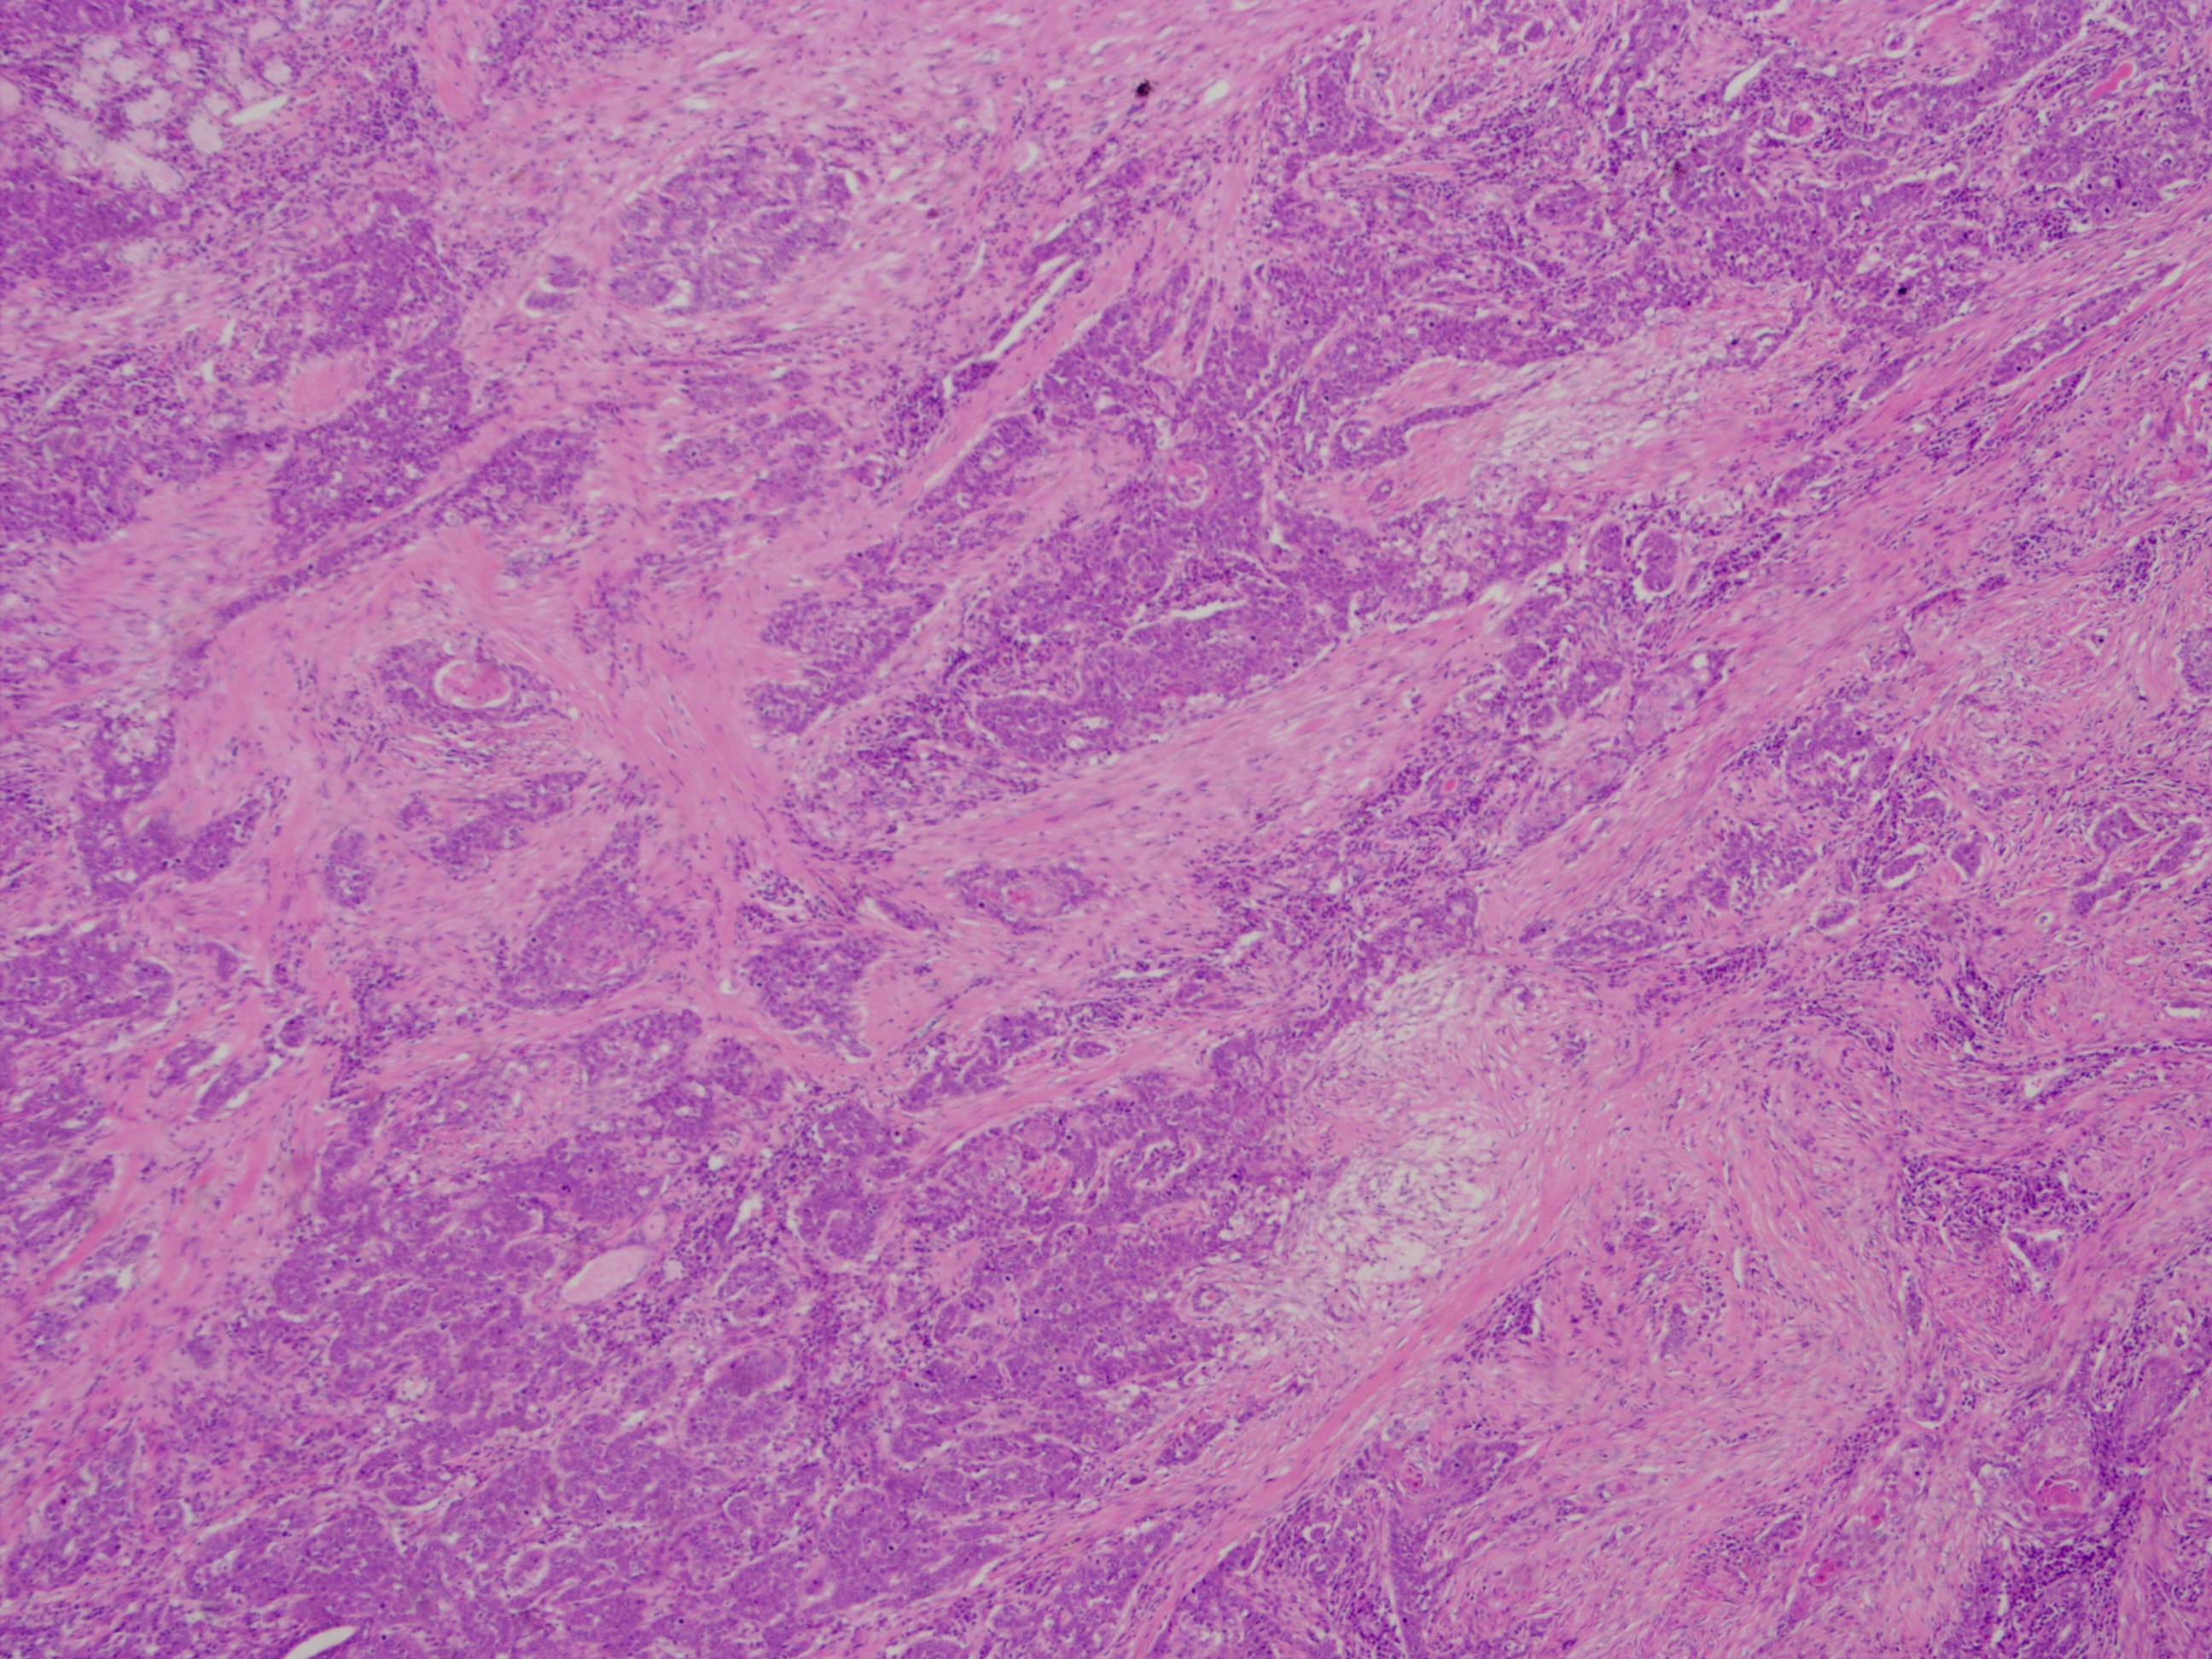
Figure 1. H&E, original magnification ×40.
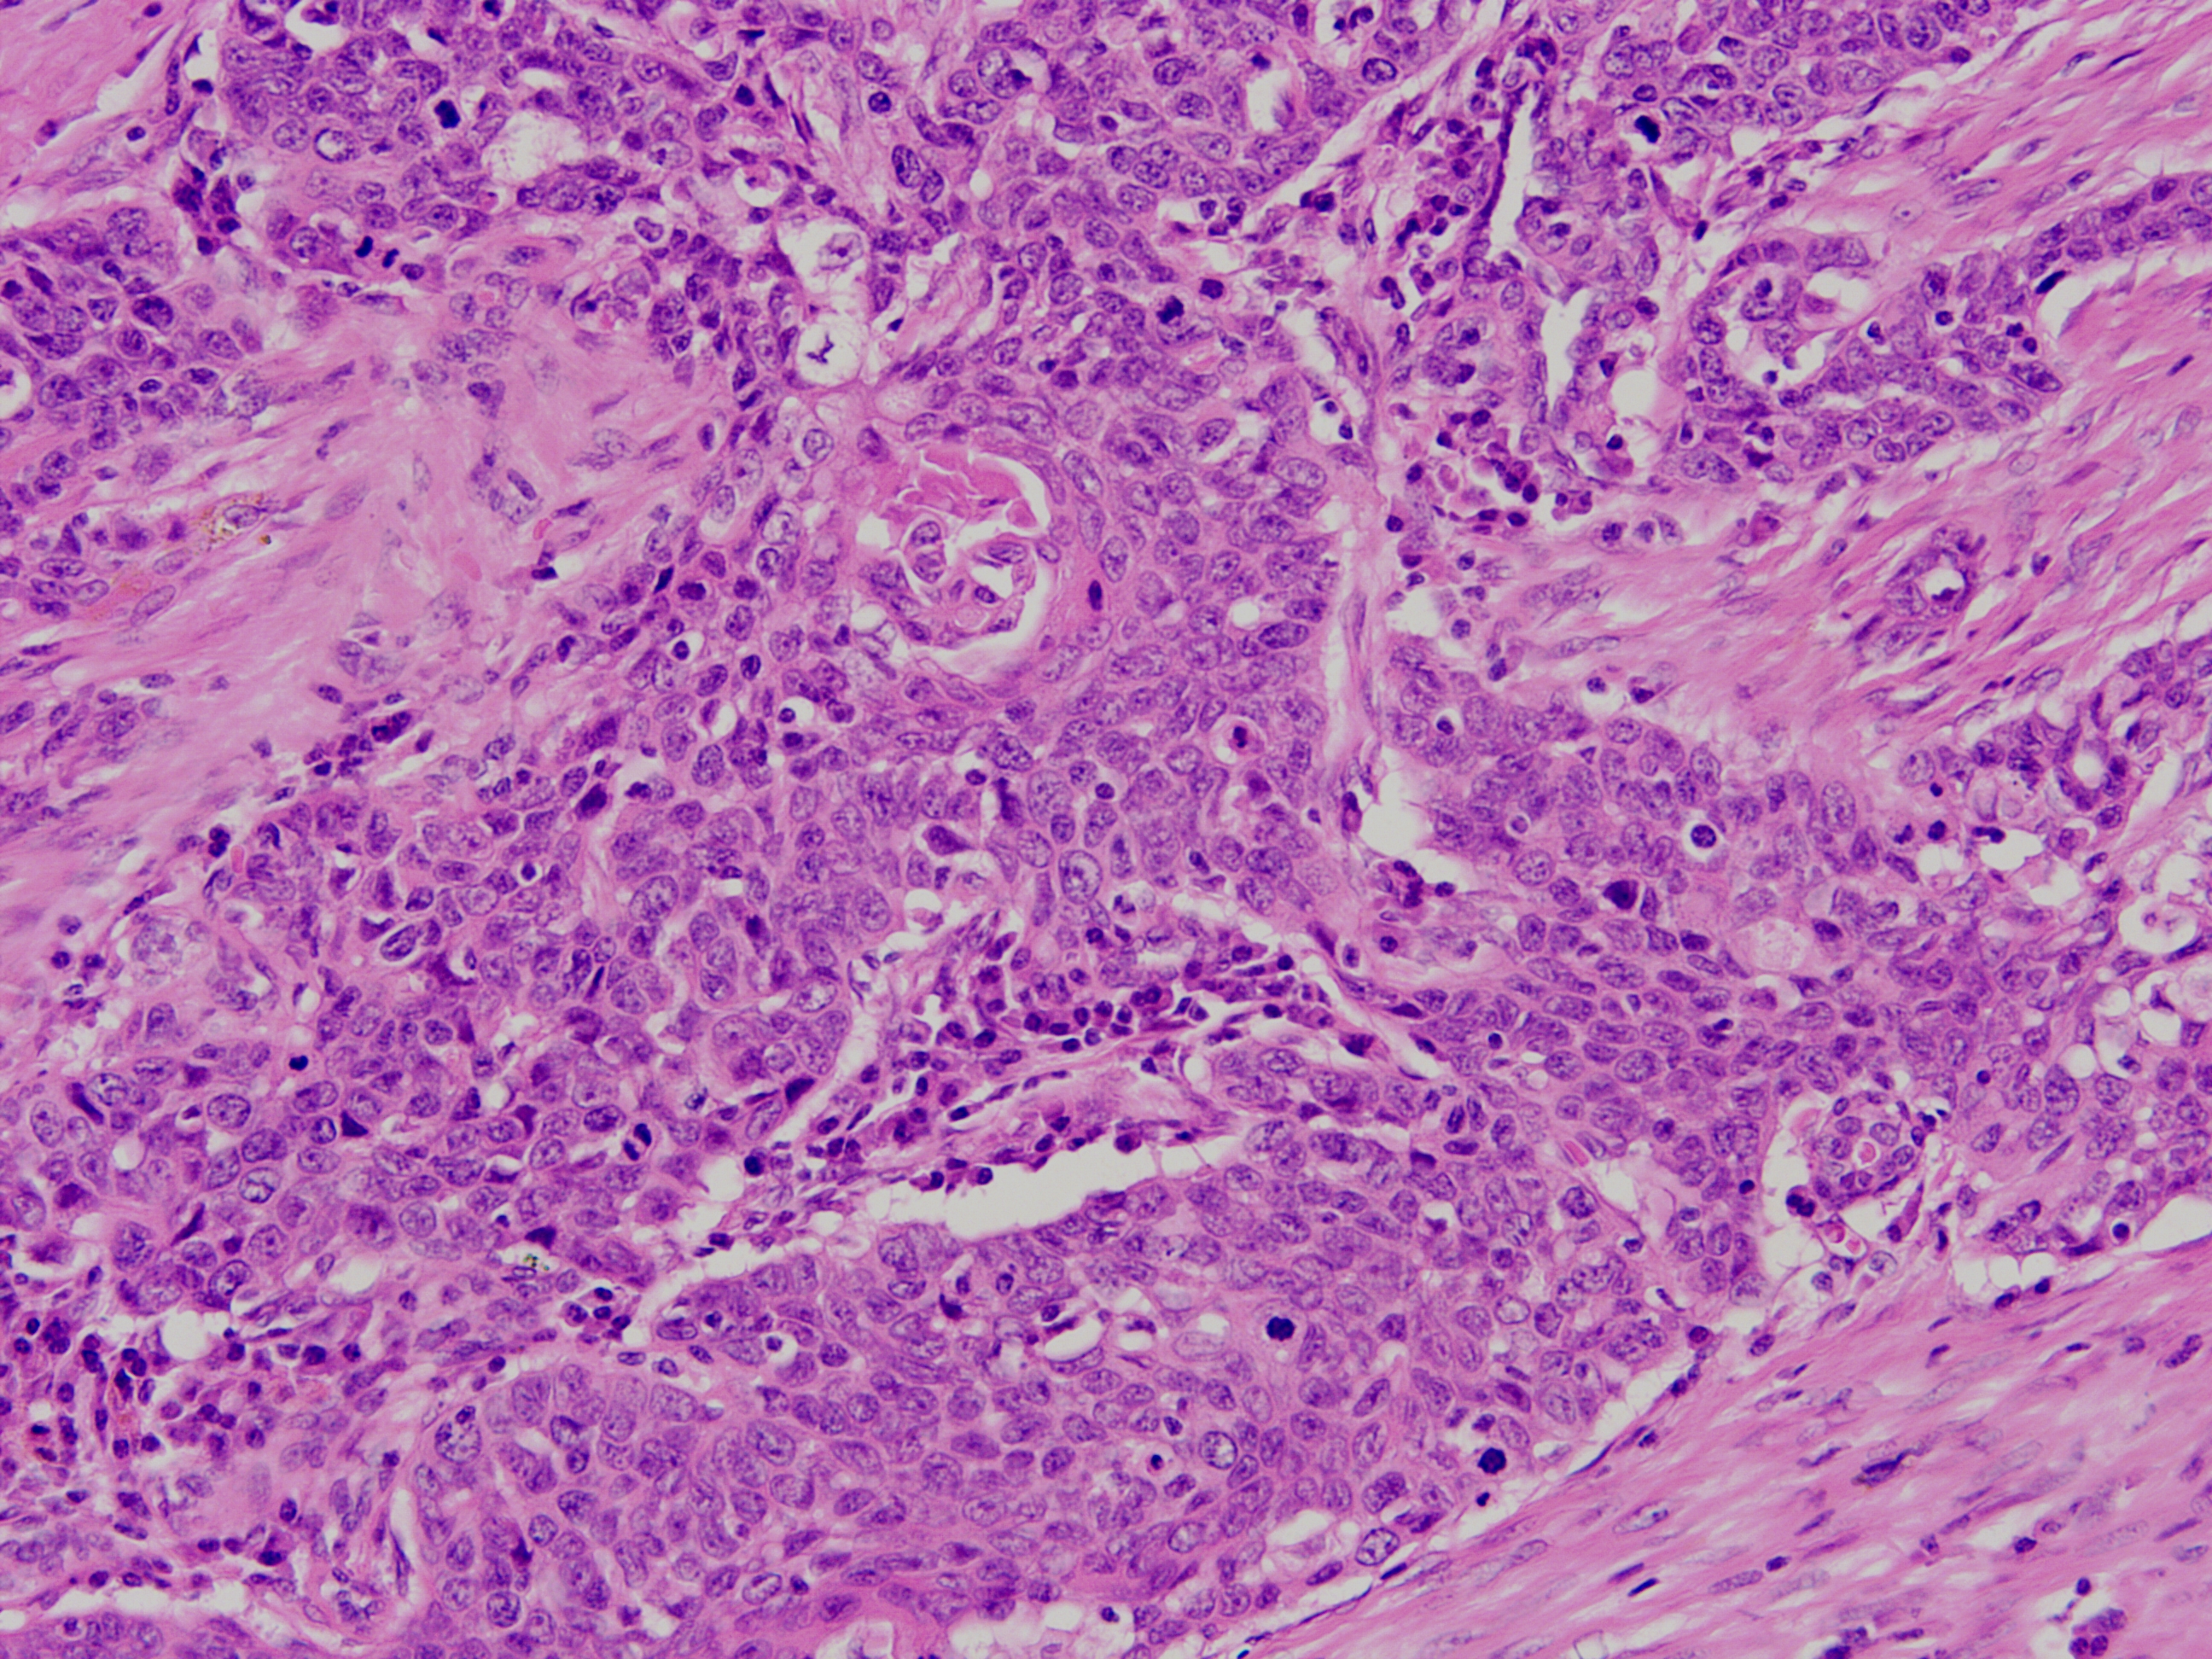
Figure 2. H&E, original magnification ×200.
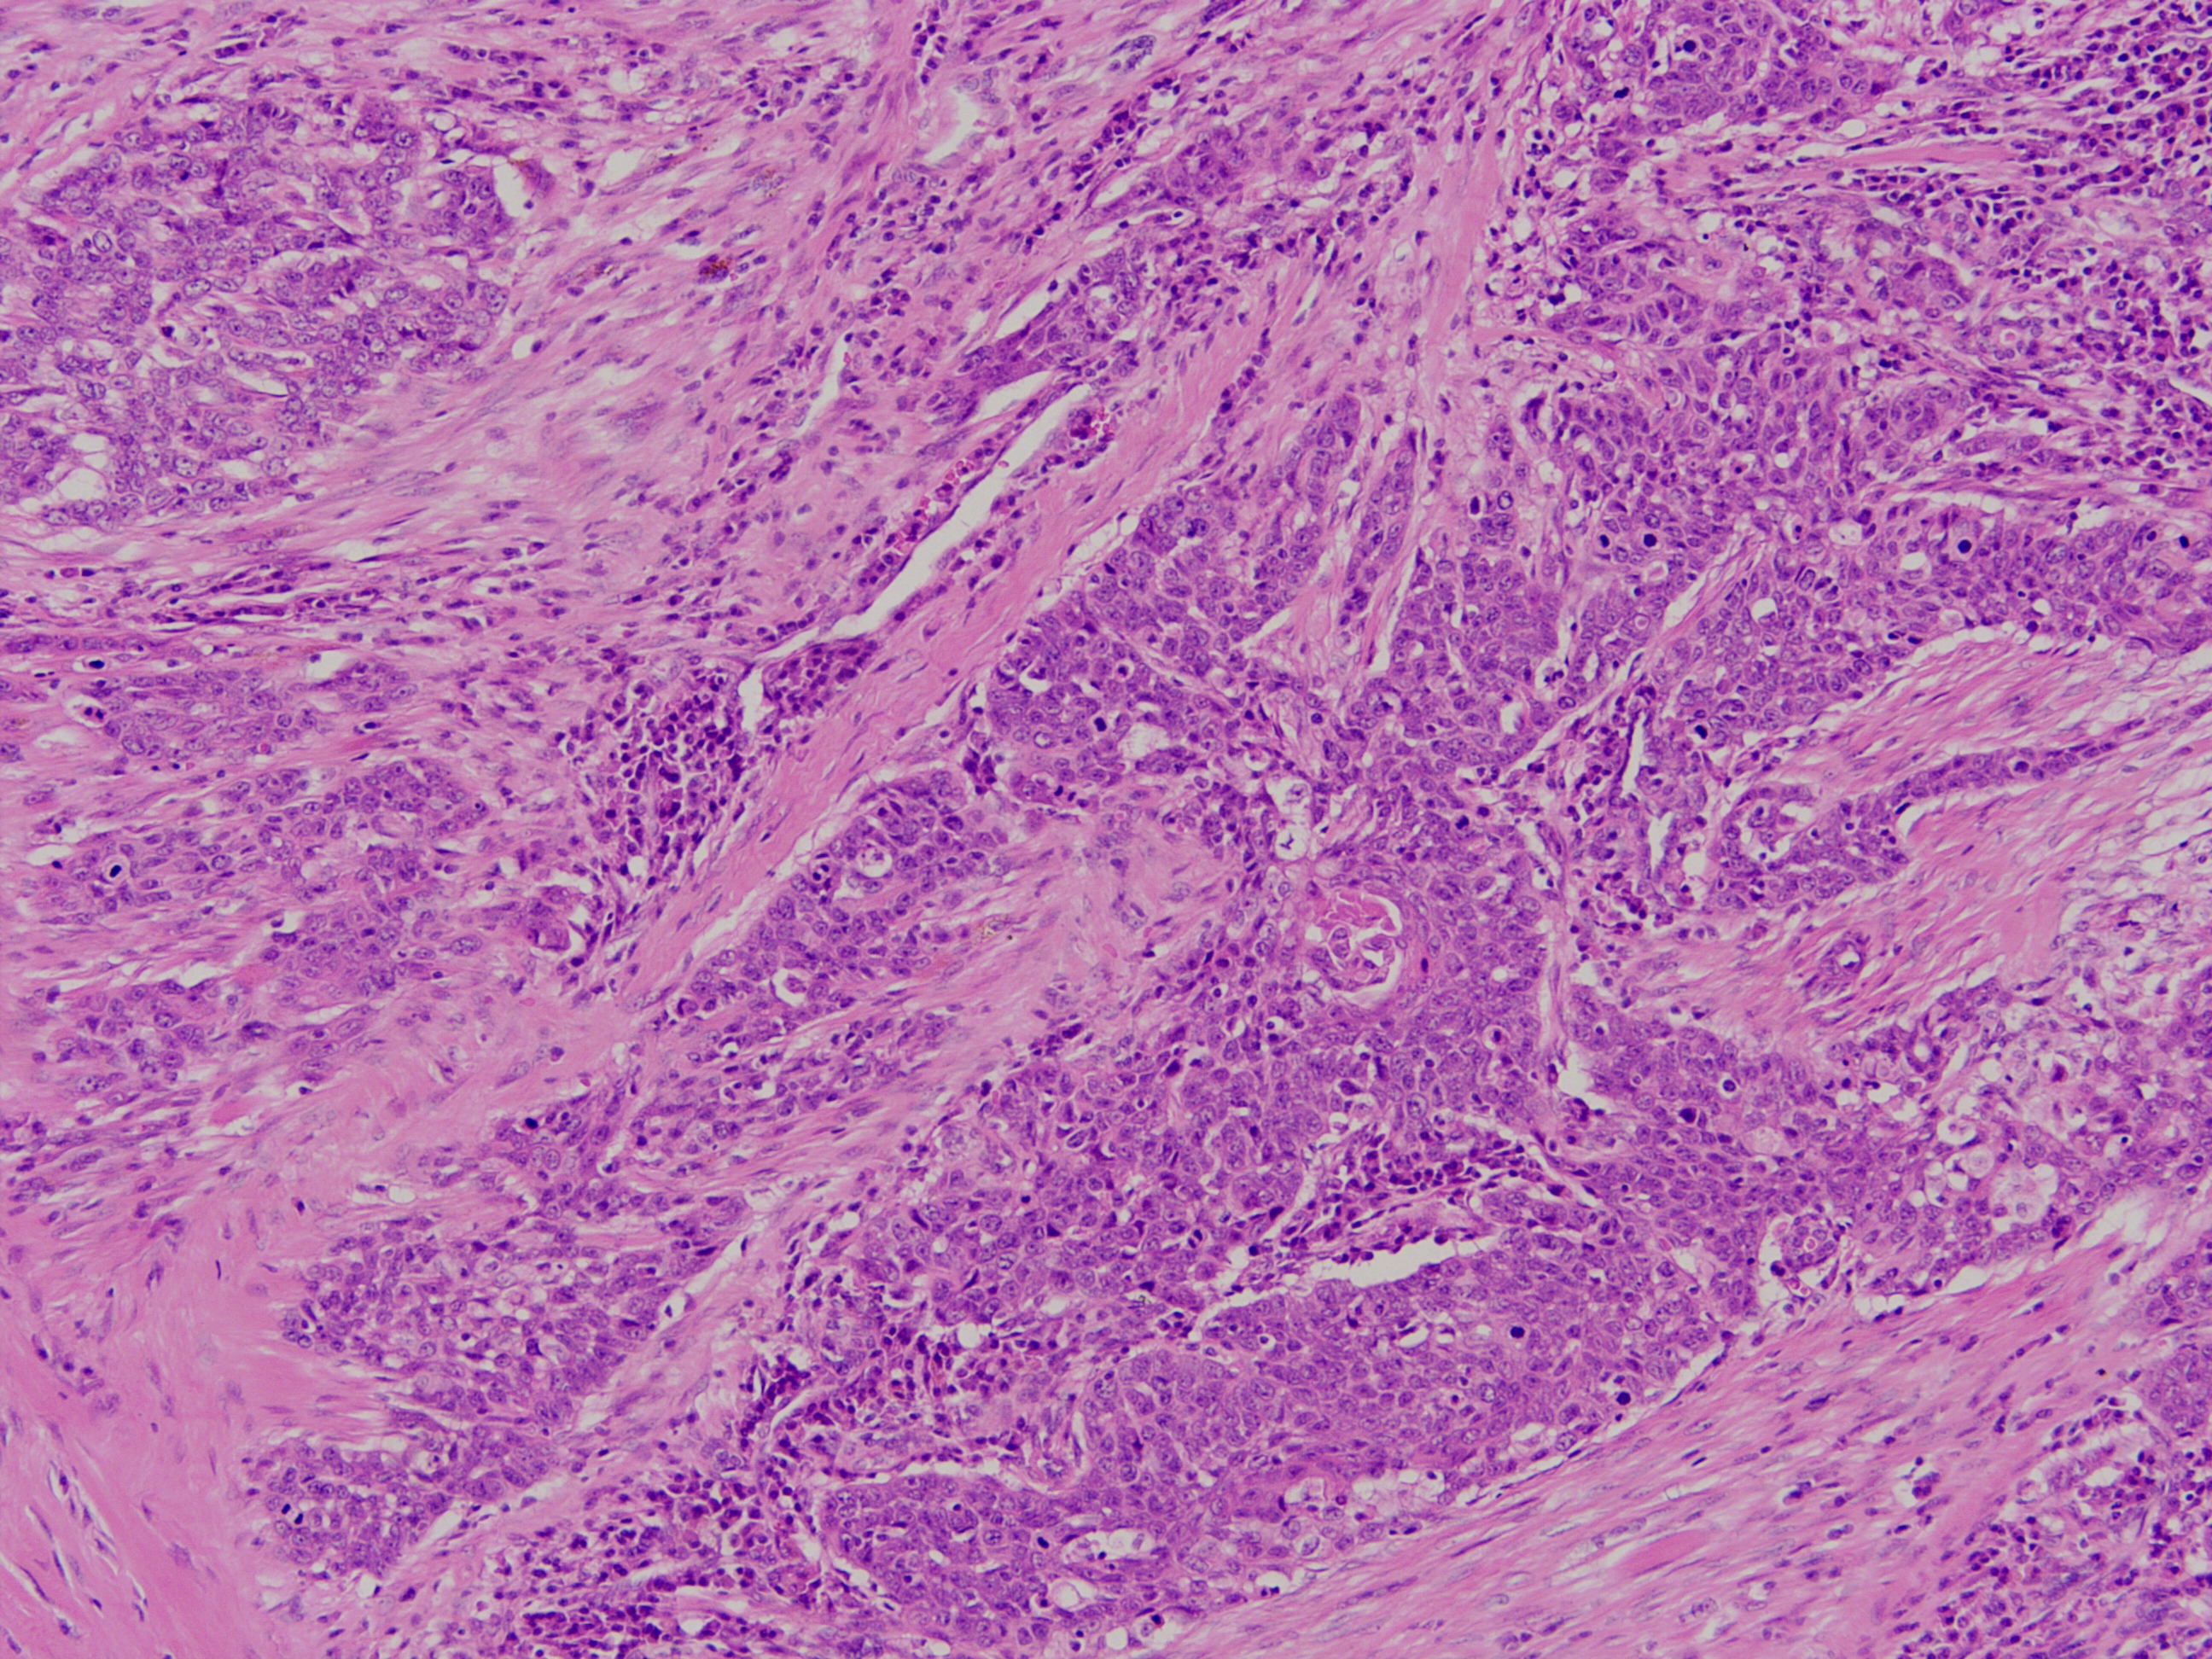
Figure 3. H&E, original magnification ×100.
H&E section from the oropharynx or palate showing the core of the tumor.
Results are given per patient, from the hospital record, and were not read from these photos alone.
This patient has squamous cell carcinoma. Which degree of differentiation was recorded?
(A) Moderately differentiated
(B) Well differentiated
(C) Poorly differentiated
Answer: (C) Poorly differentiated.
Recorded findings include perineural invasion (PNI) and lymph node metastasis. There is no record of vascular invasion. The resection margin was recorded as clear of tumor.